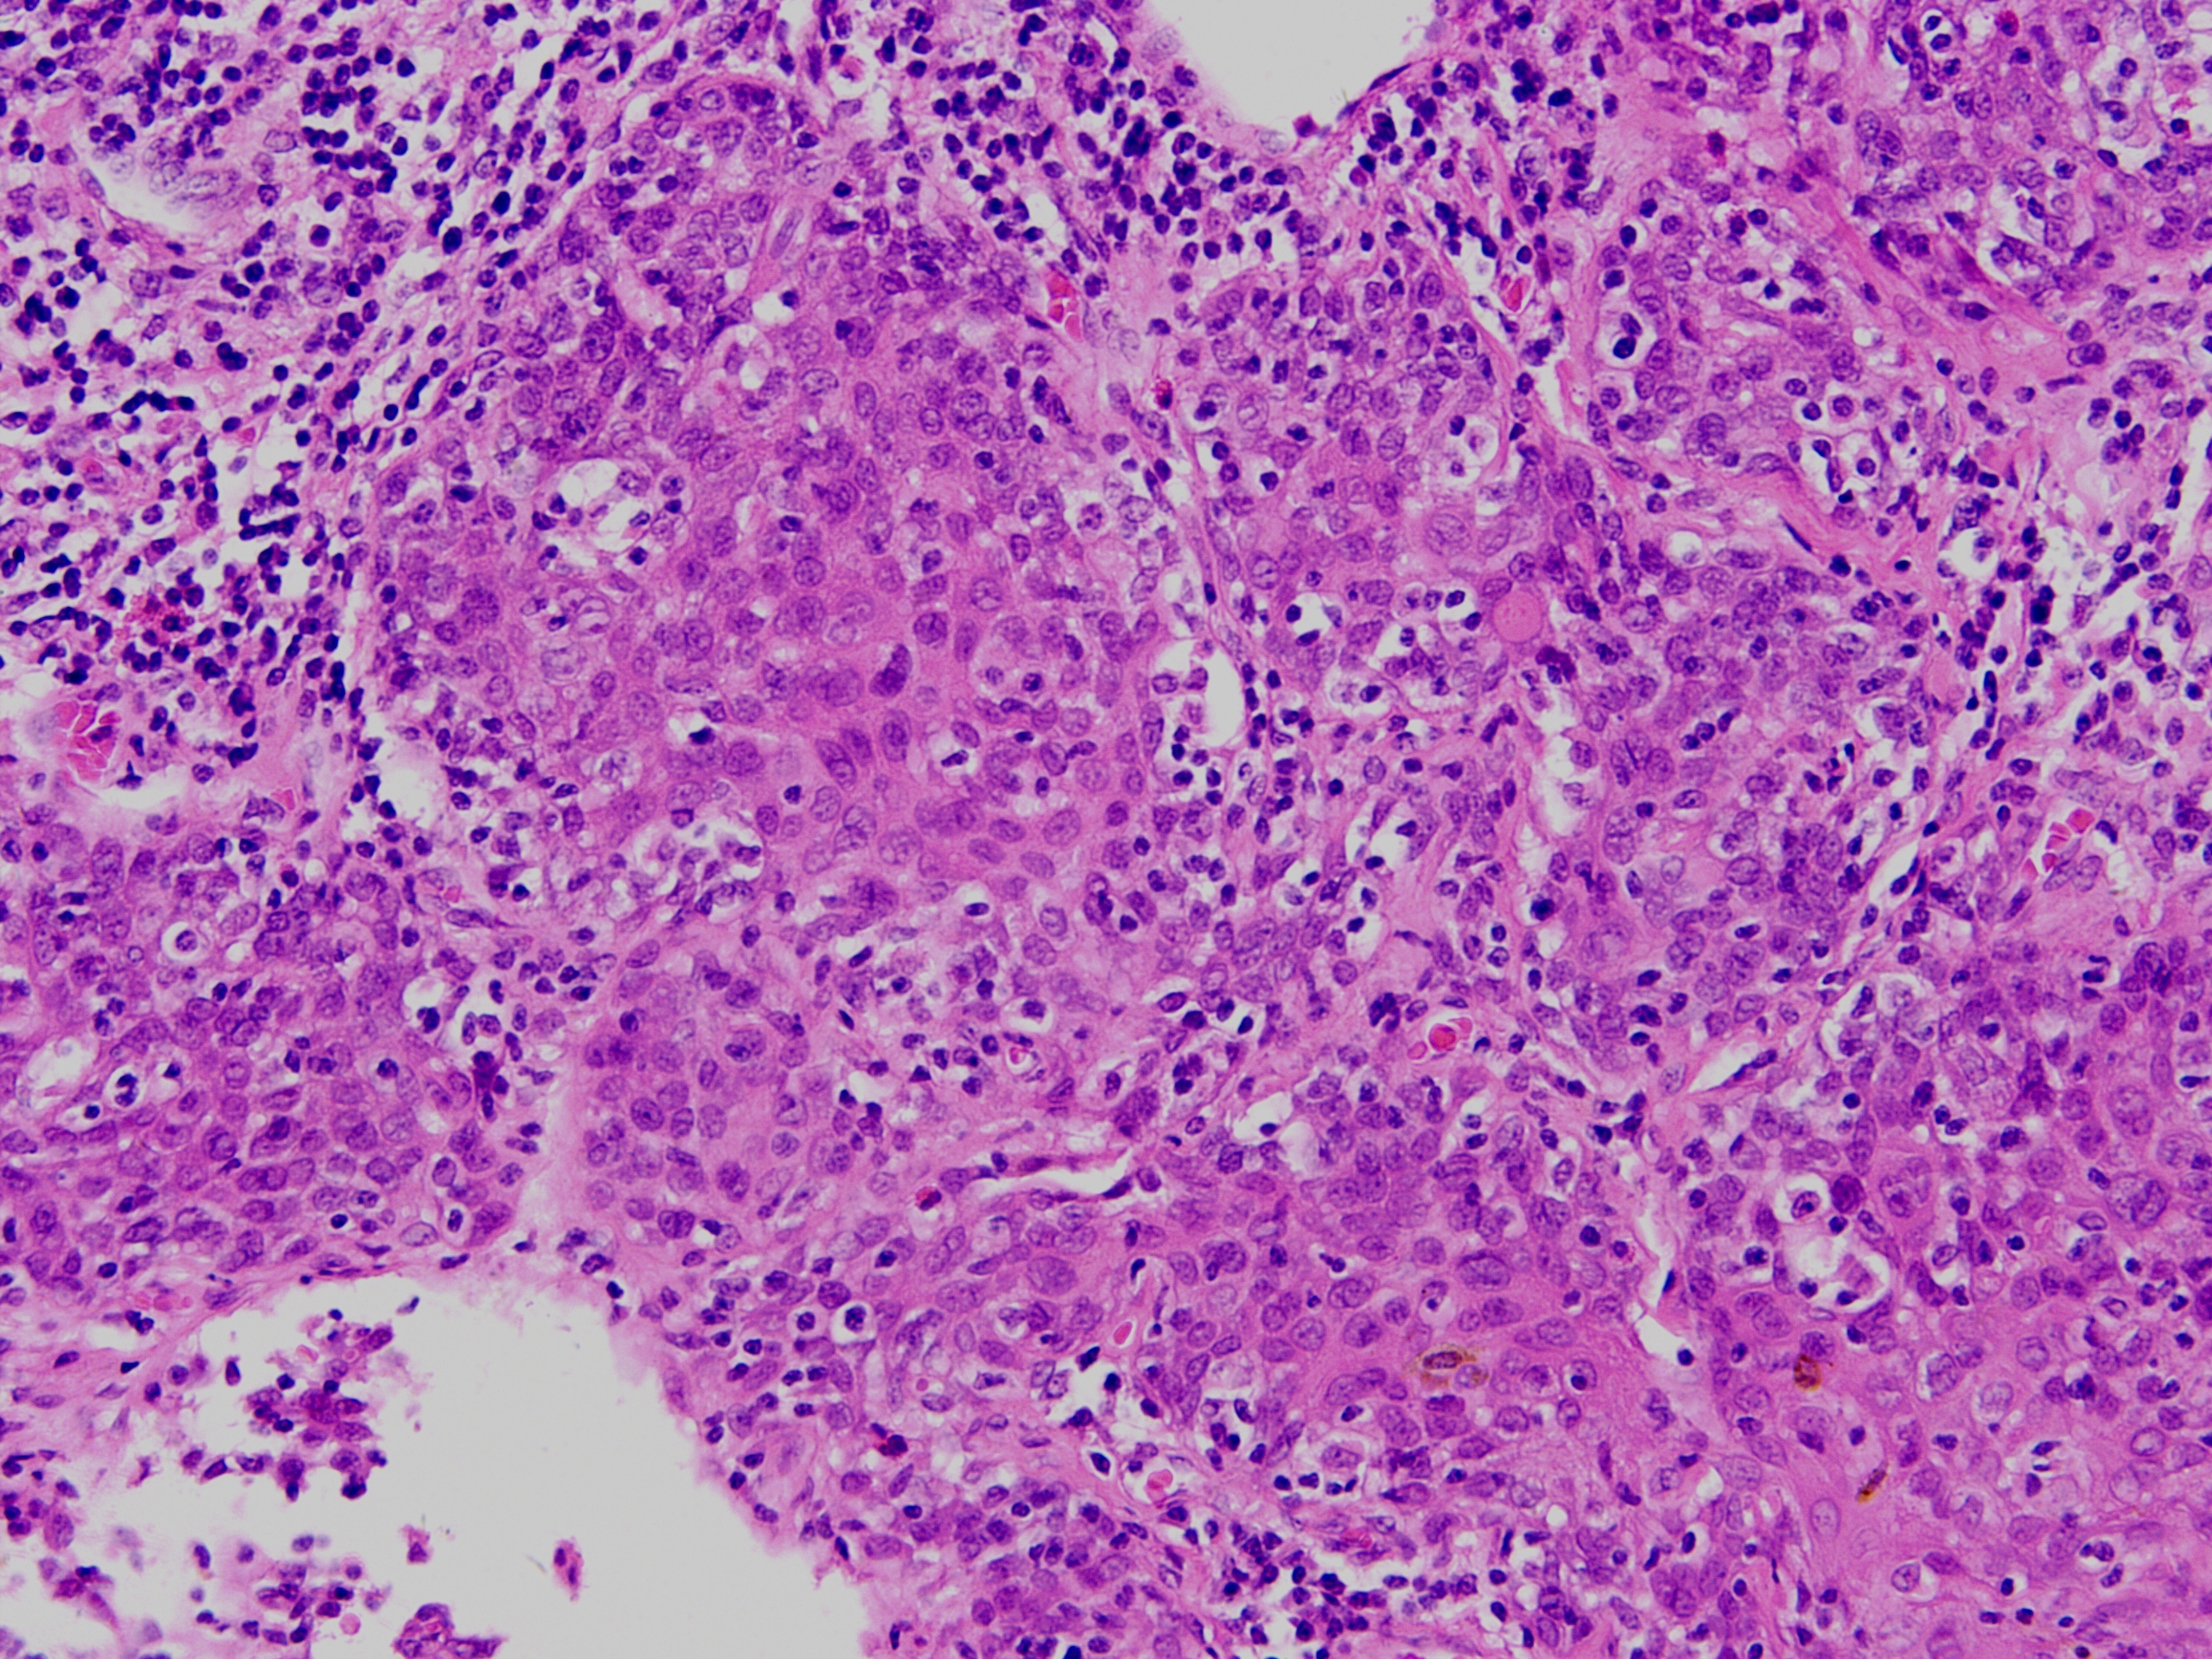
Above: 20× objective.
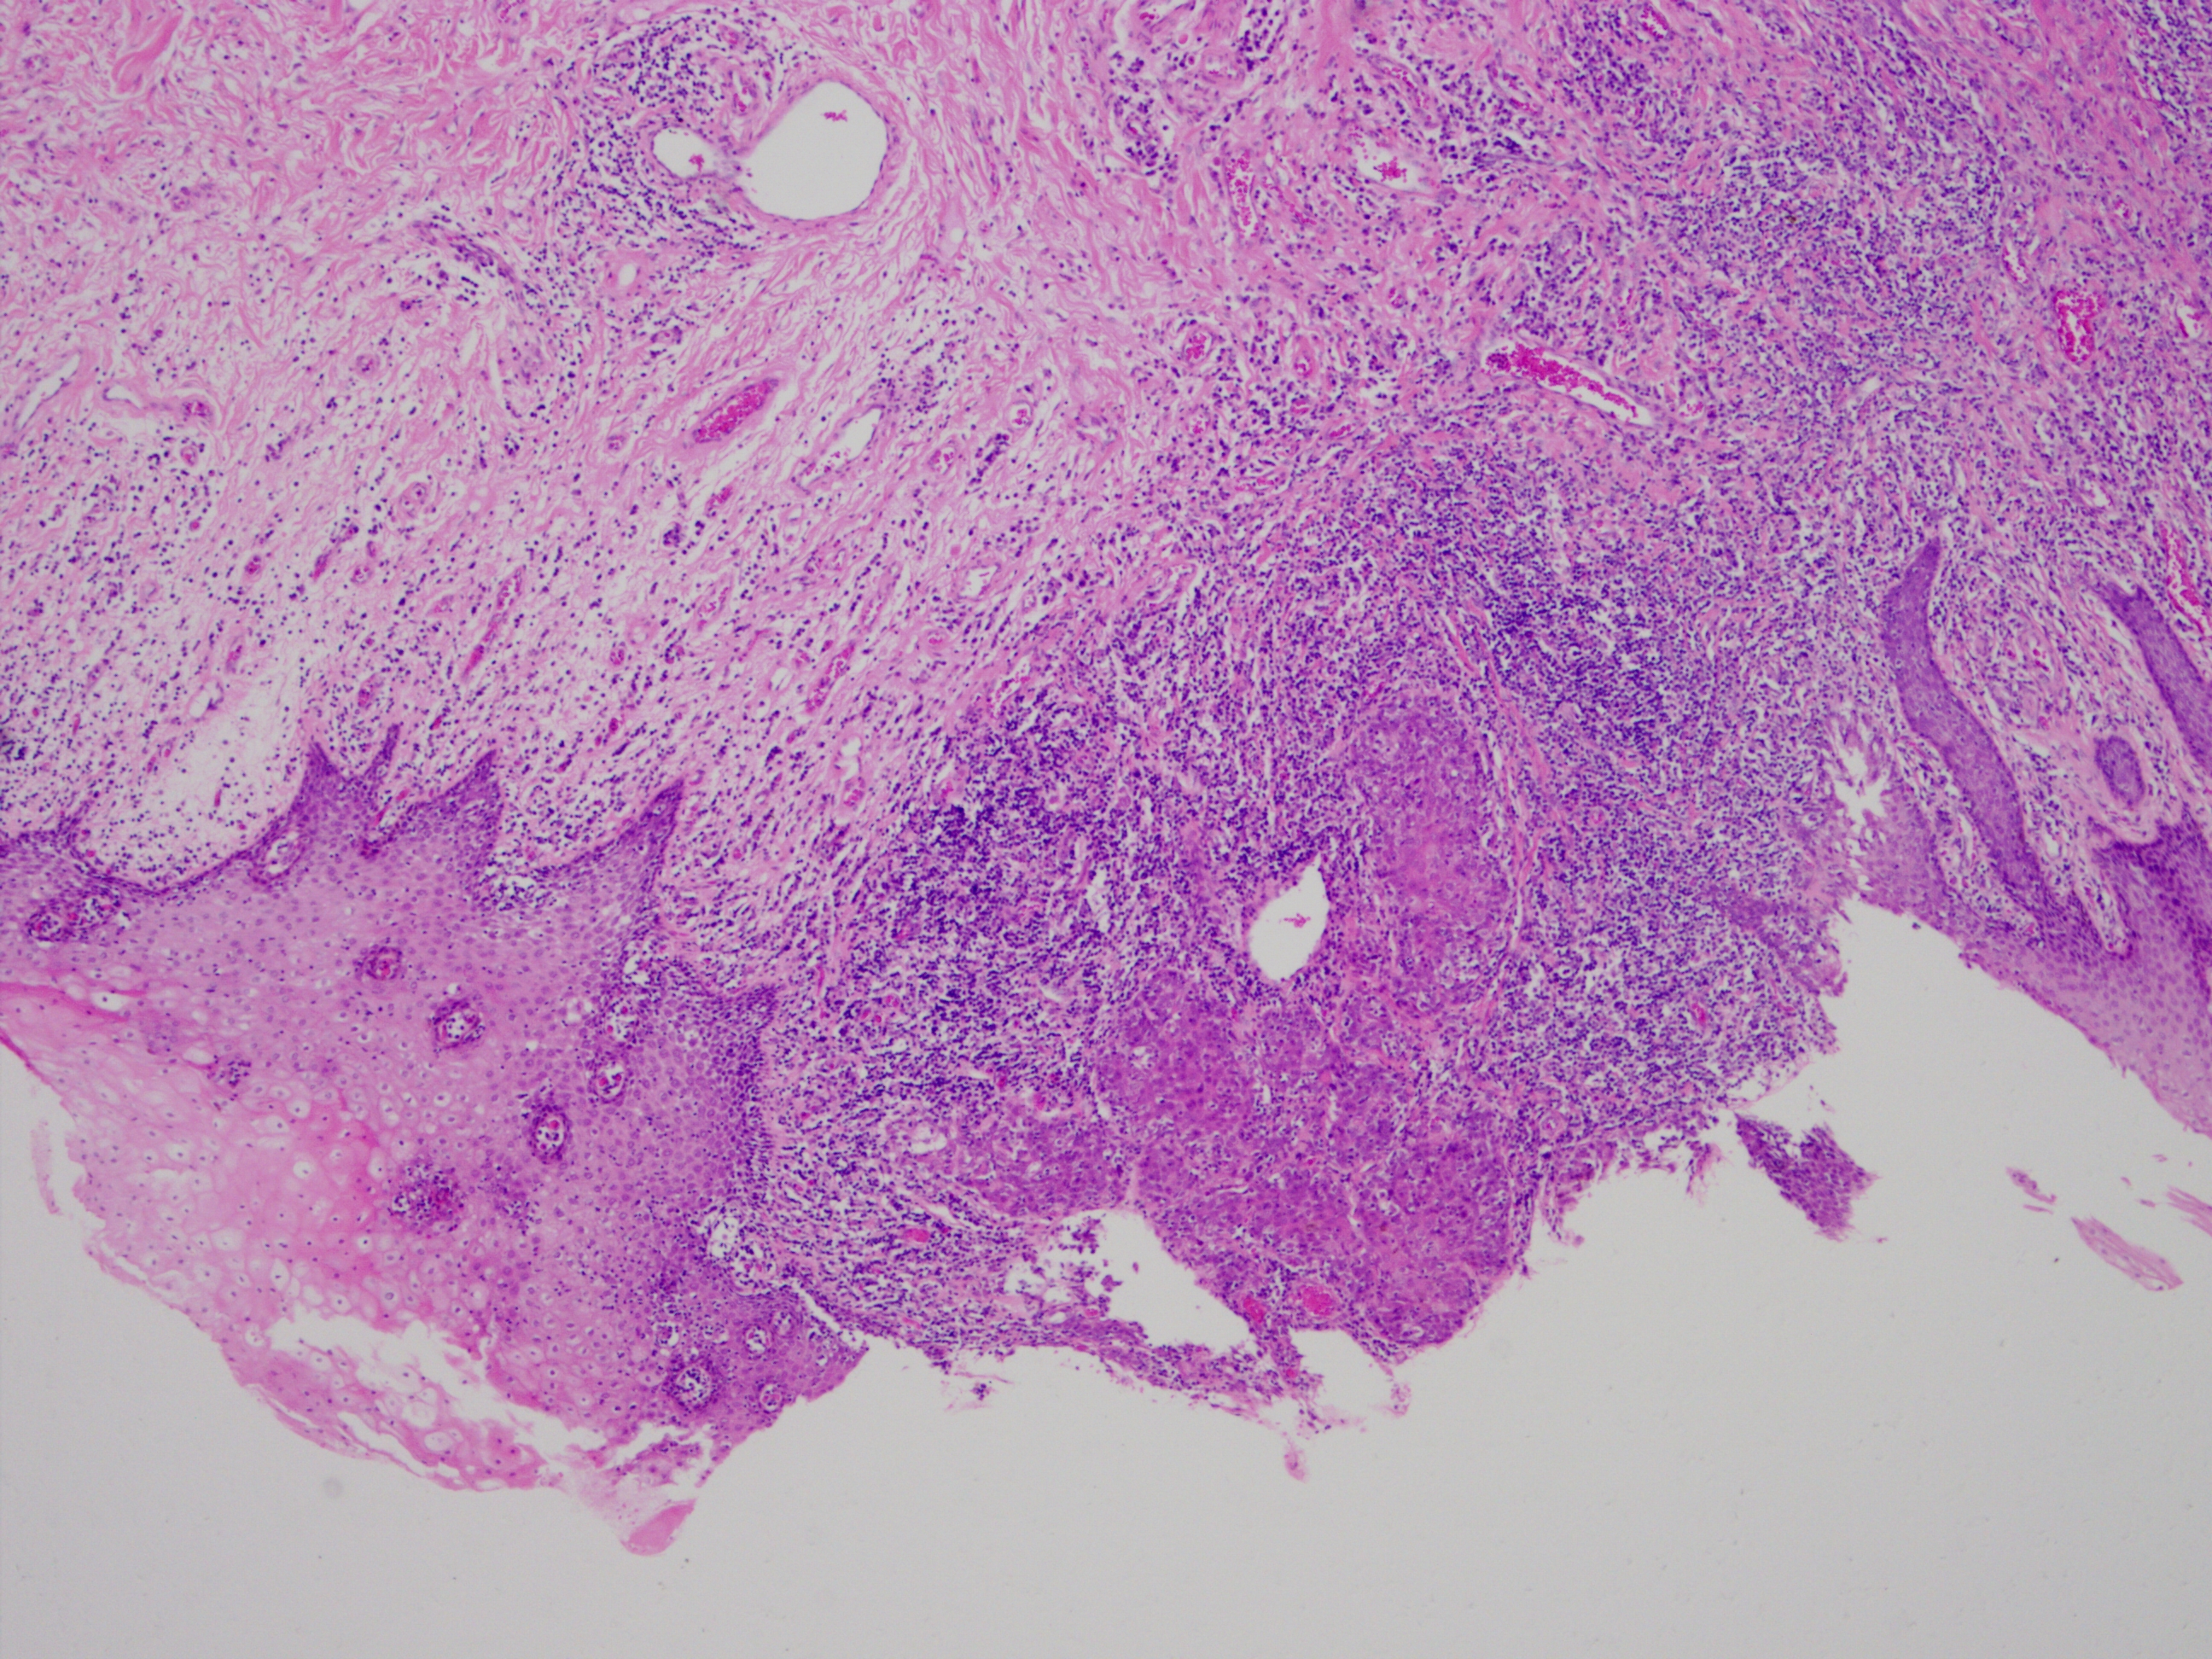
Above: 4× objective.
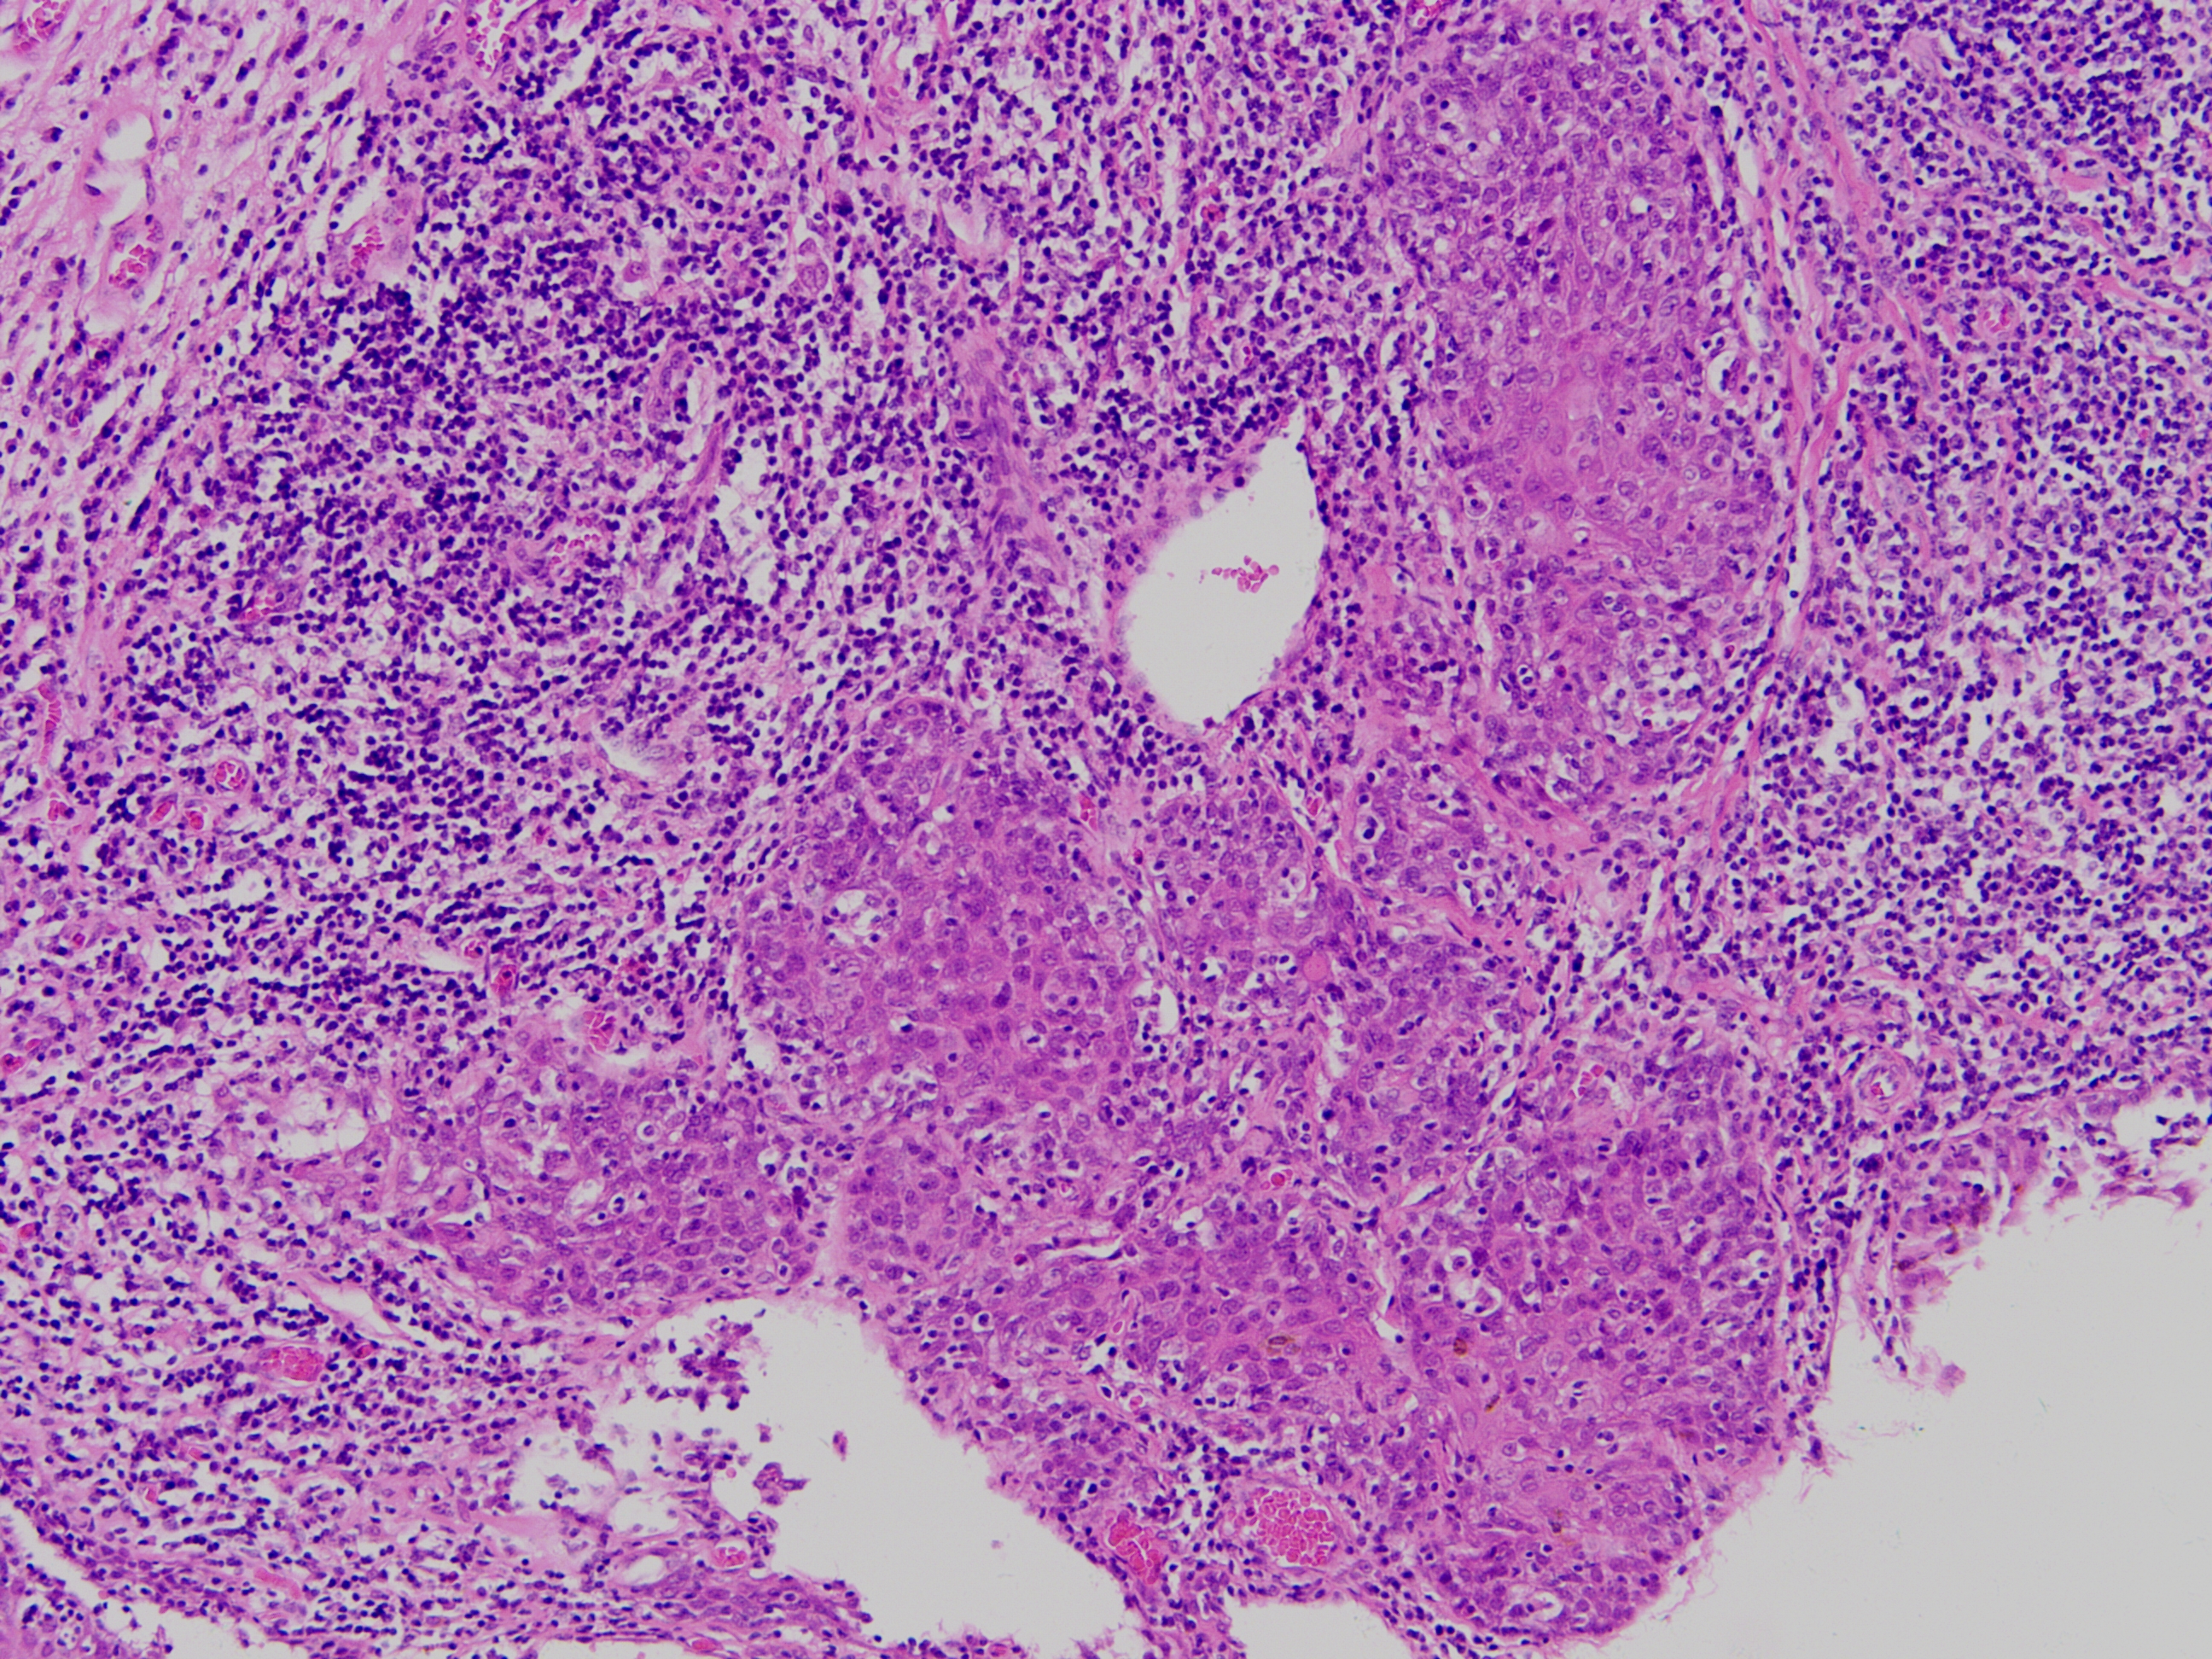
Above: 10× objective.
H&E-stained tissue from a patient who had surgery for a lesion of the inner cheek. The photos show the tumor.
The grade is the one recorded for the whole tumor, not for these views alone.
Diagnosis: oral squamous cell carcinoma
Differentiation: moderately differentiated